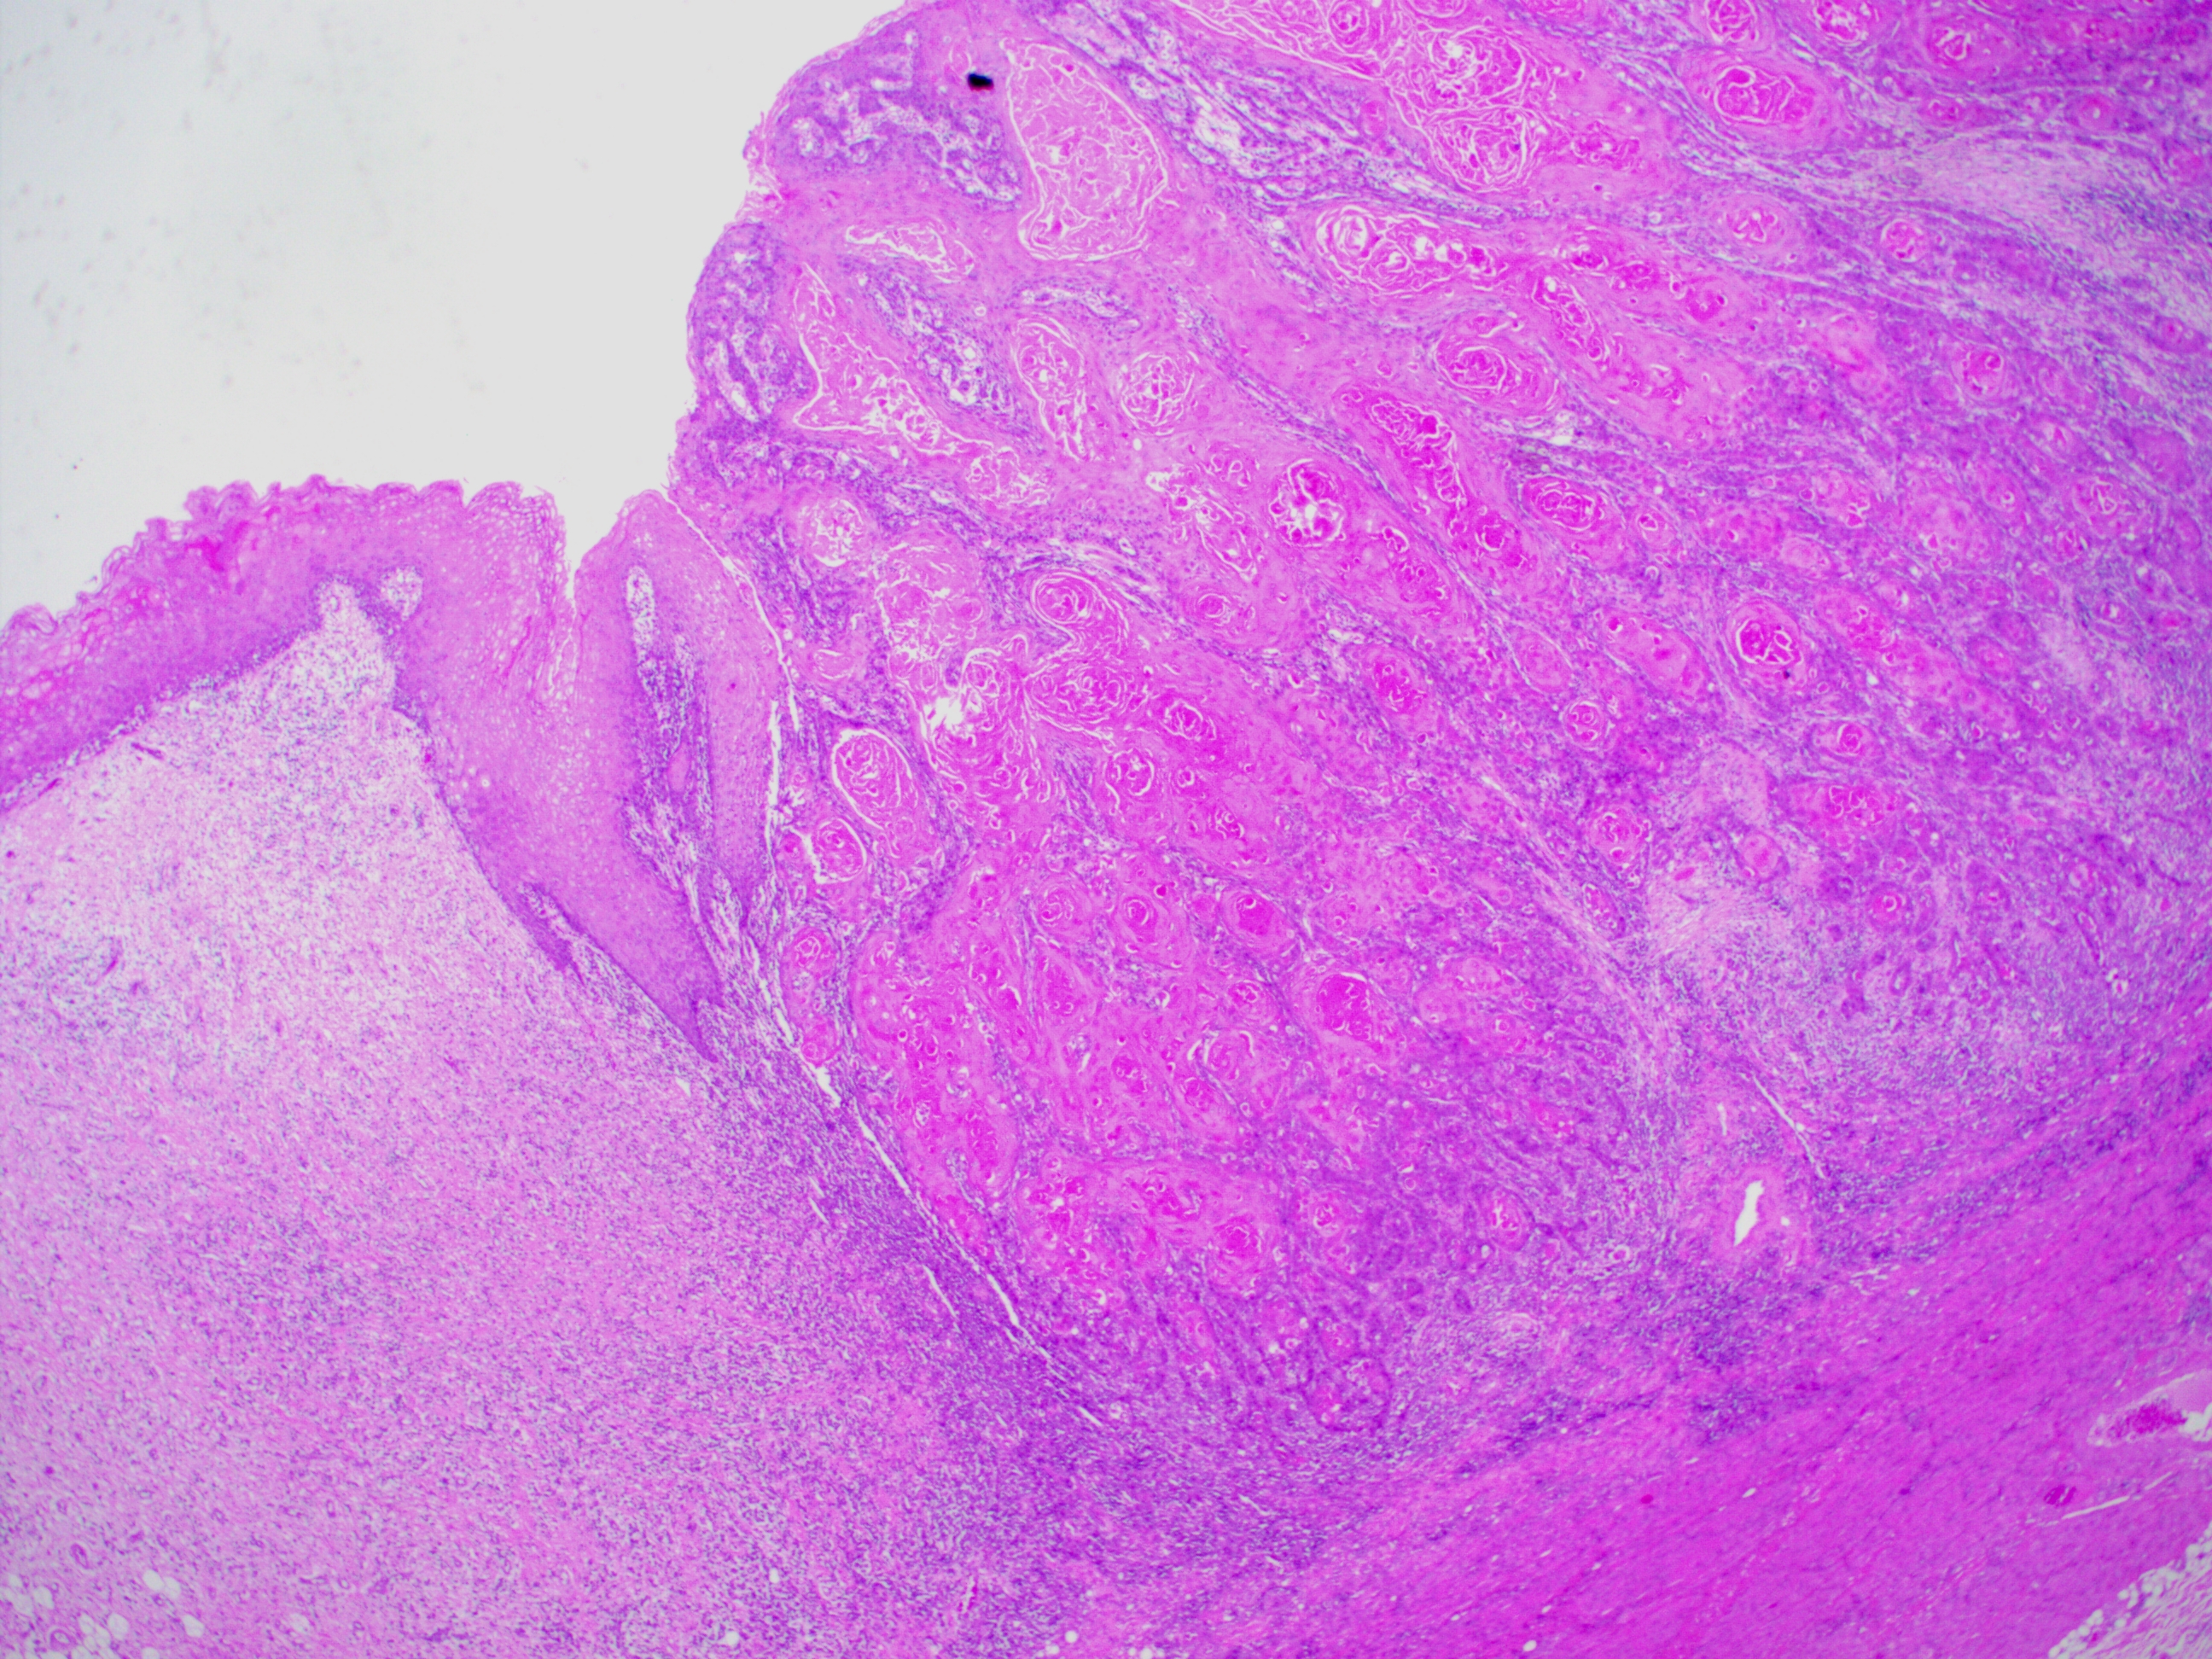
(H&E, total magnification 20×)
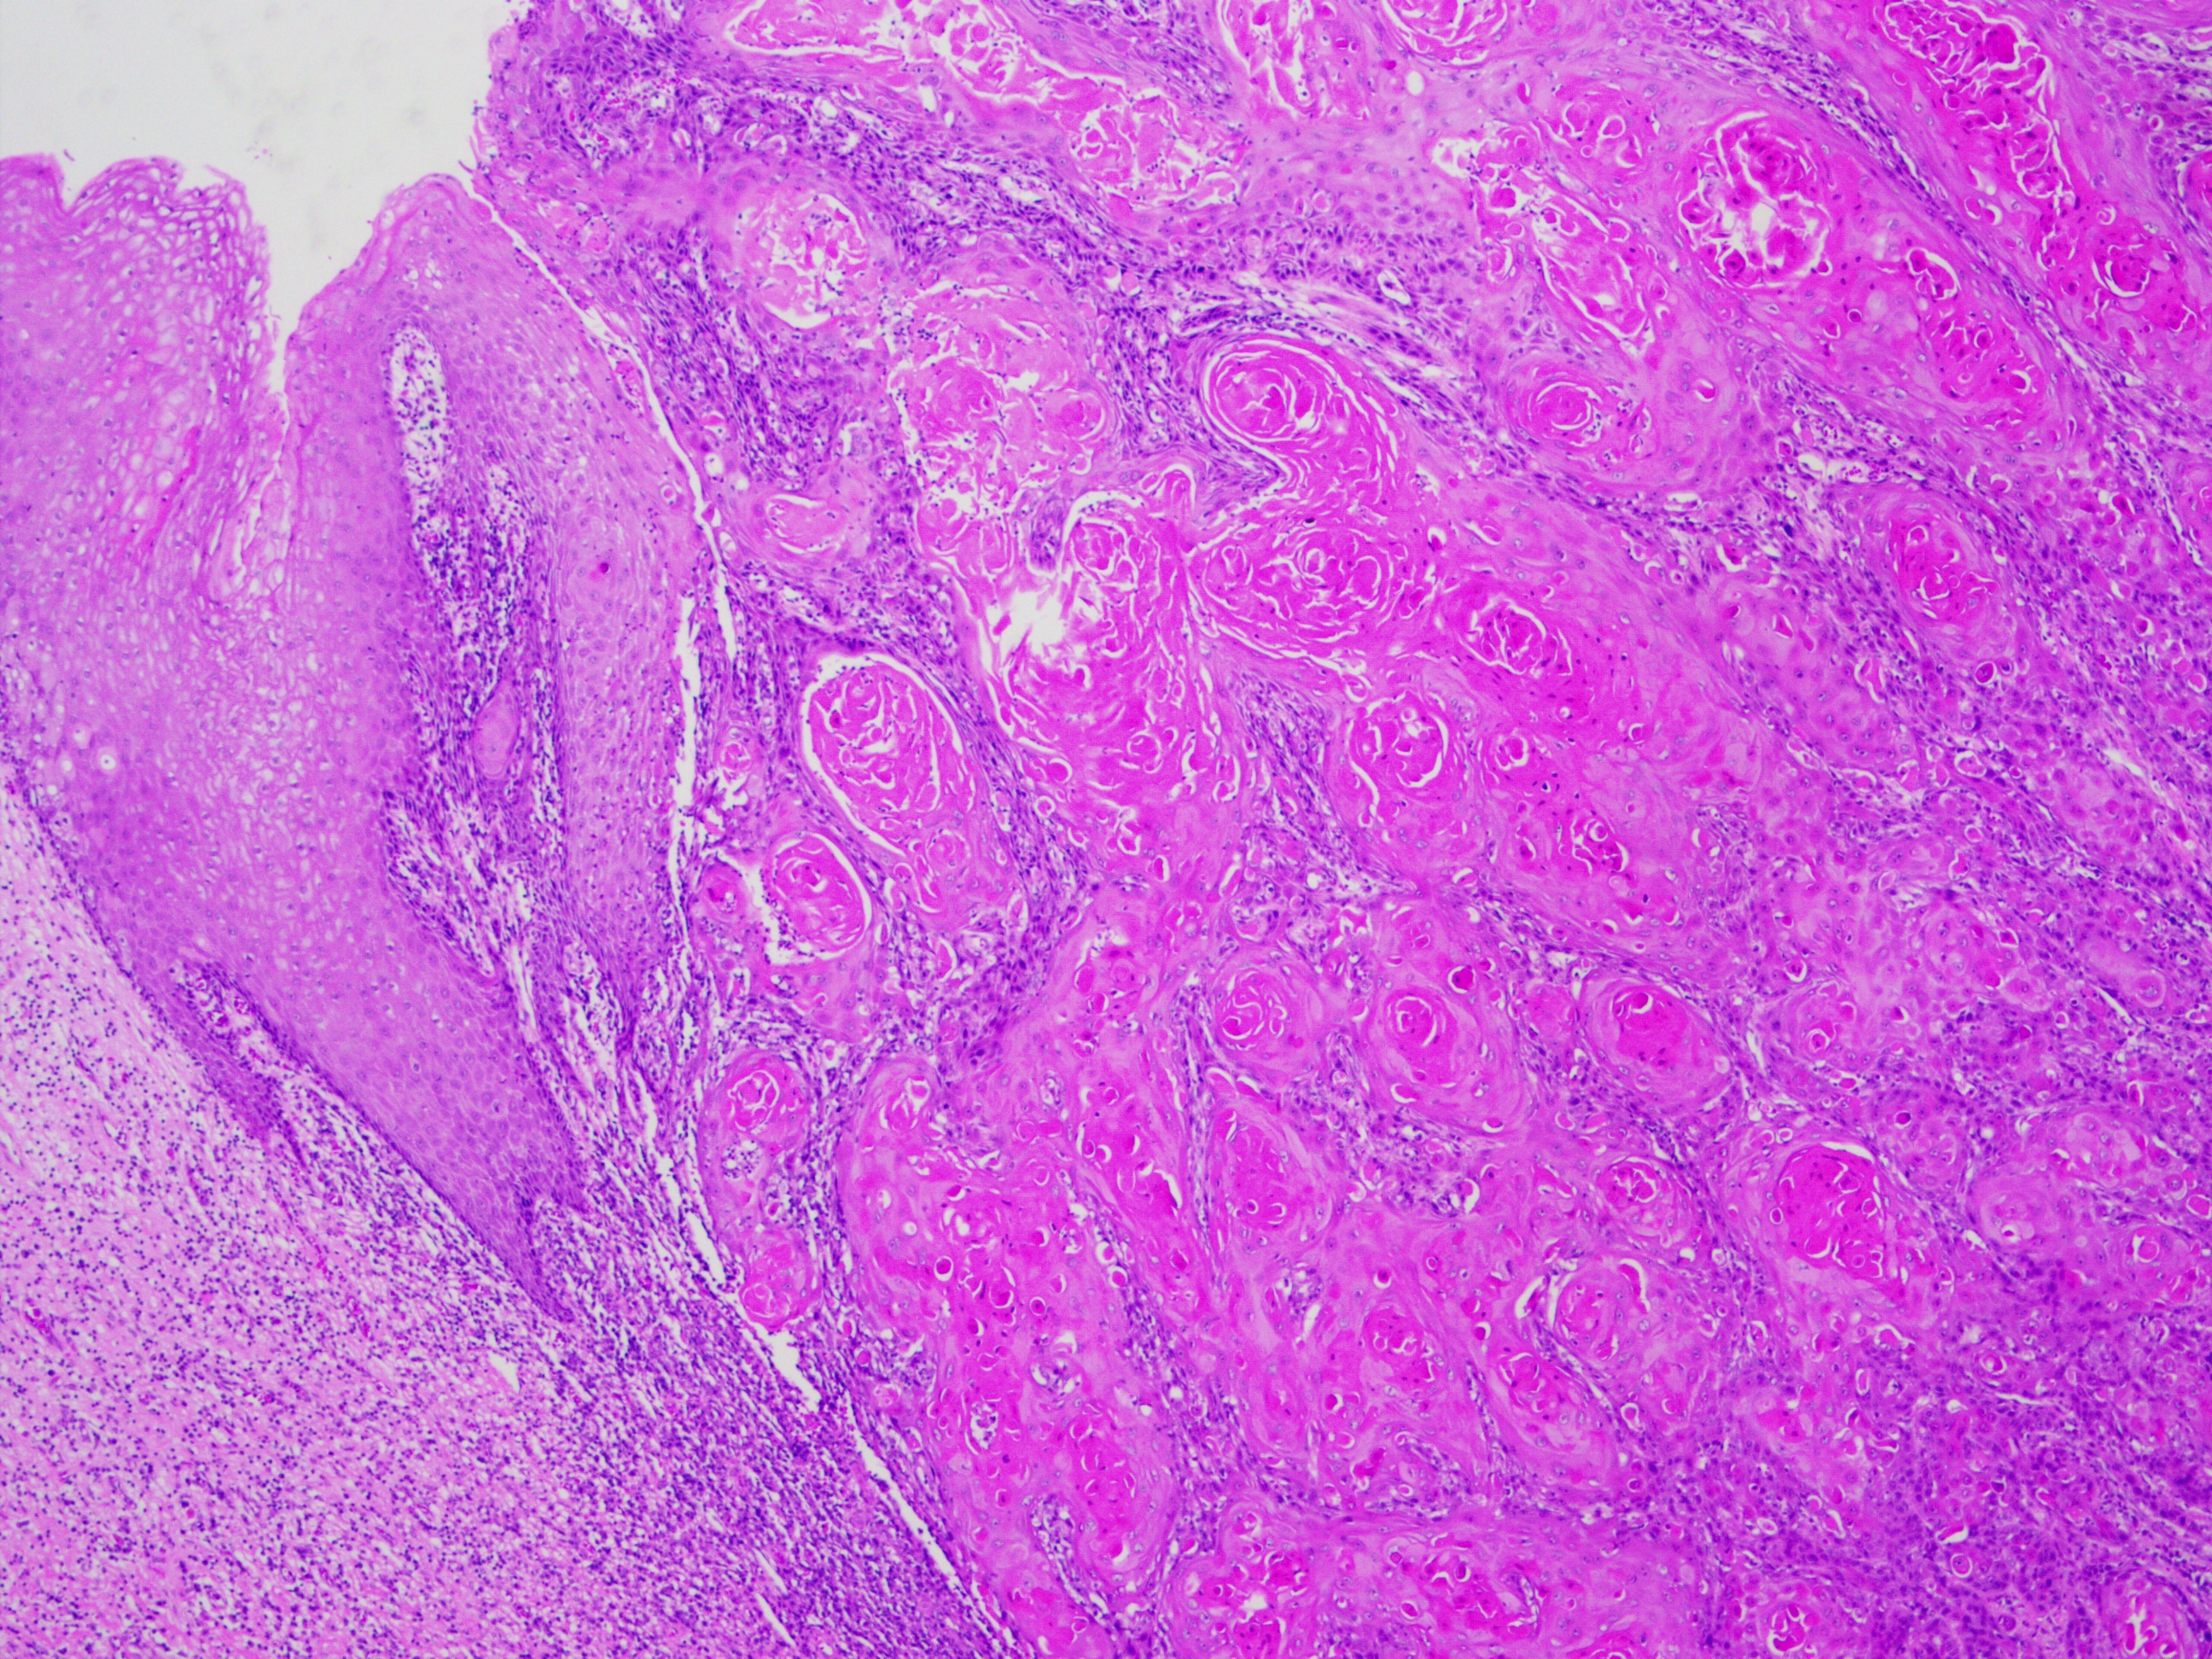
(H&E, total magnification 40×)
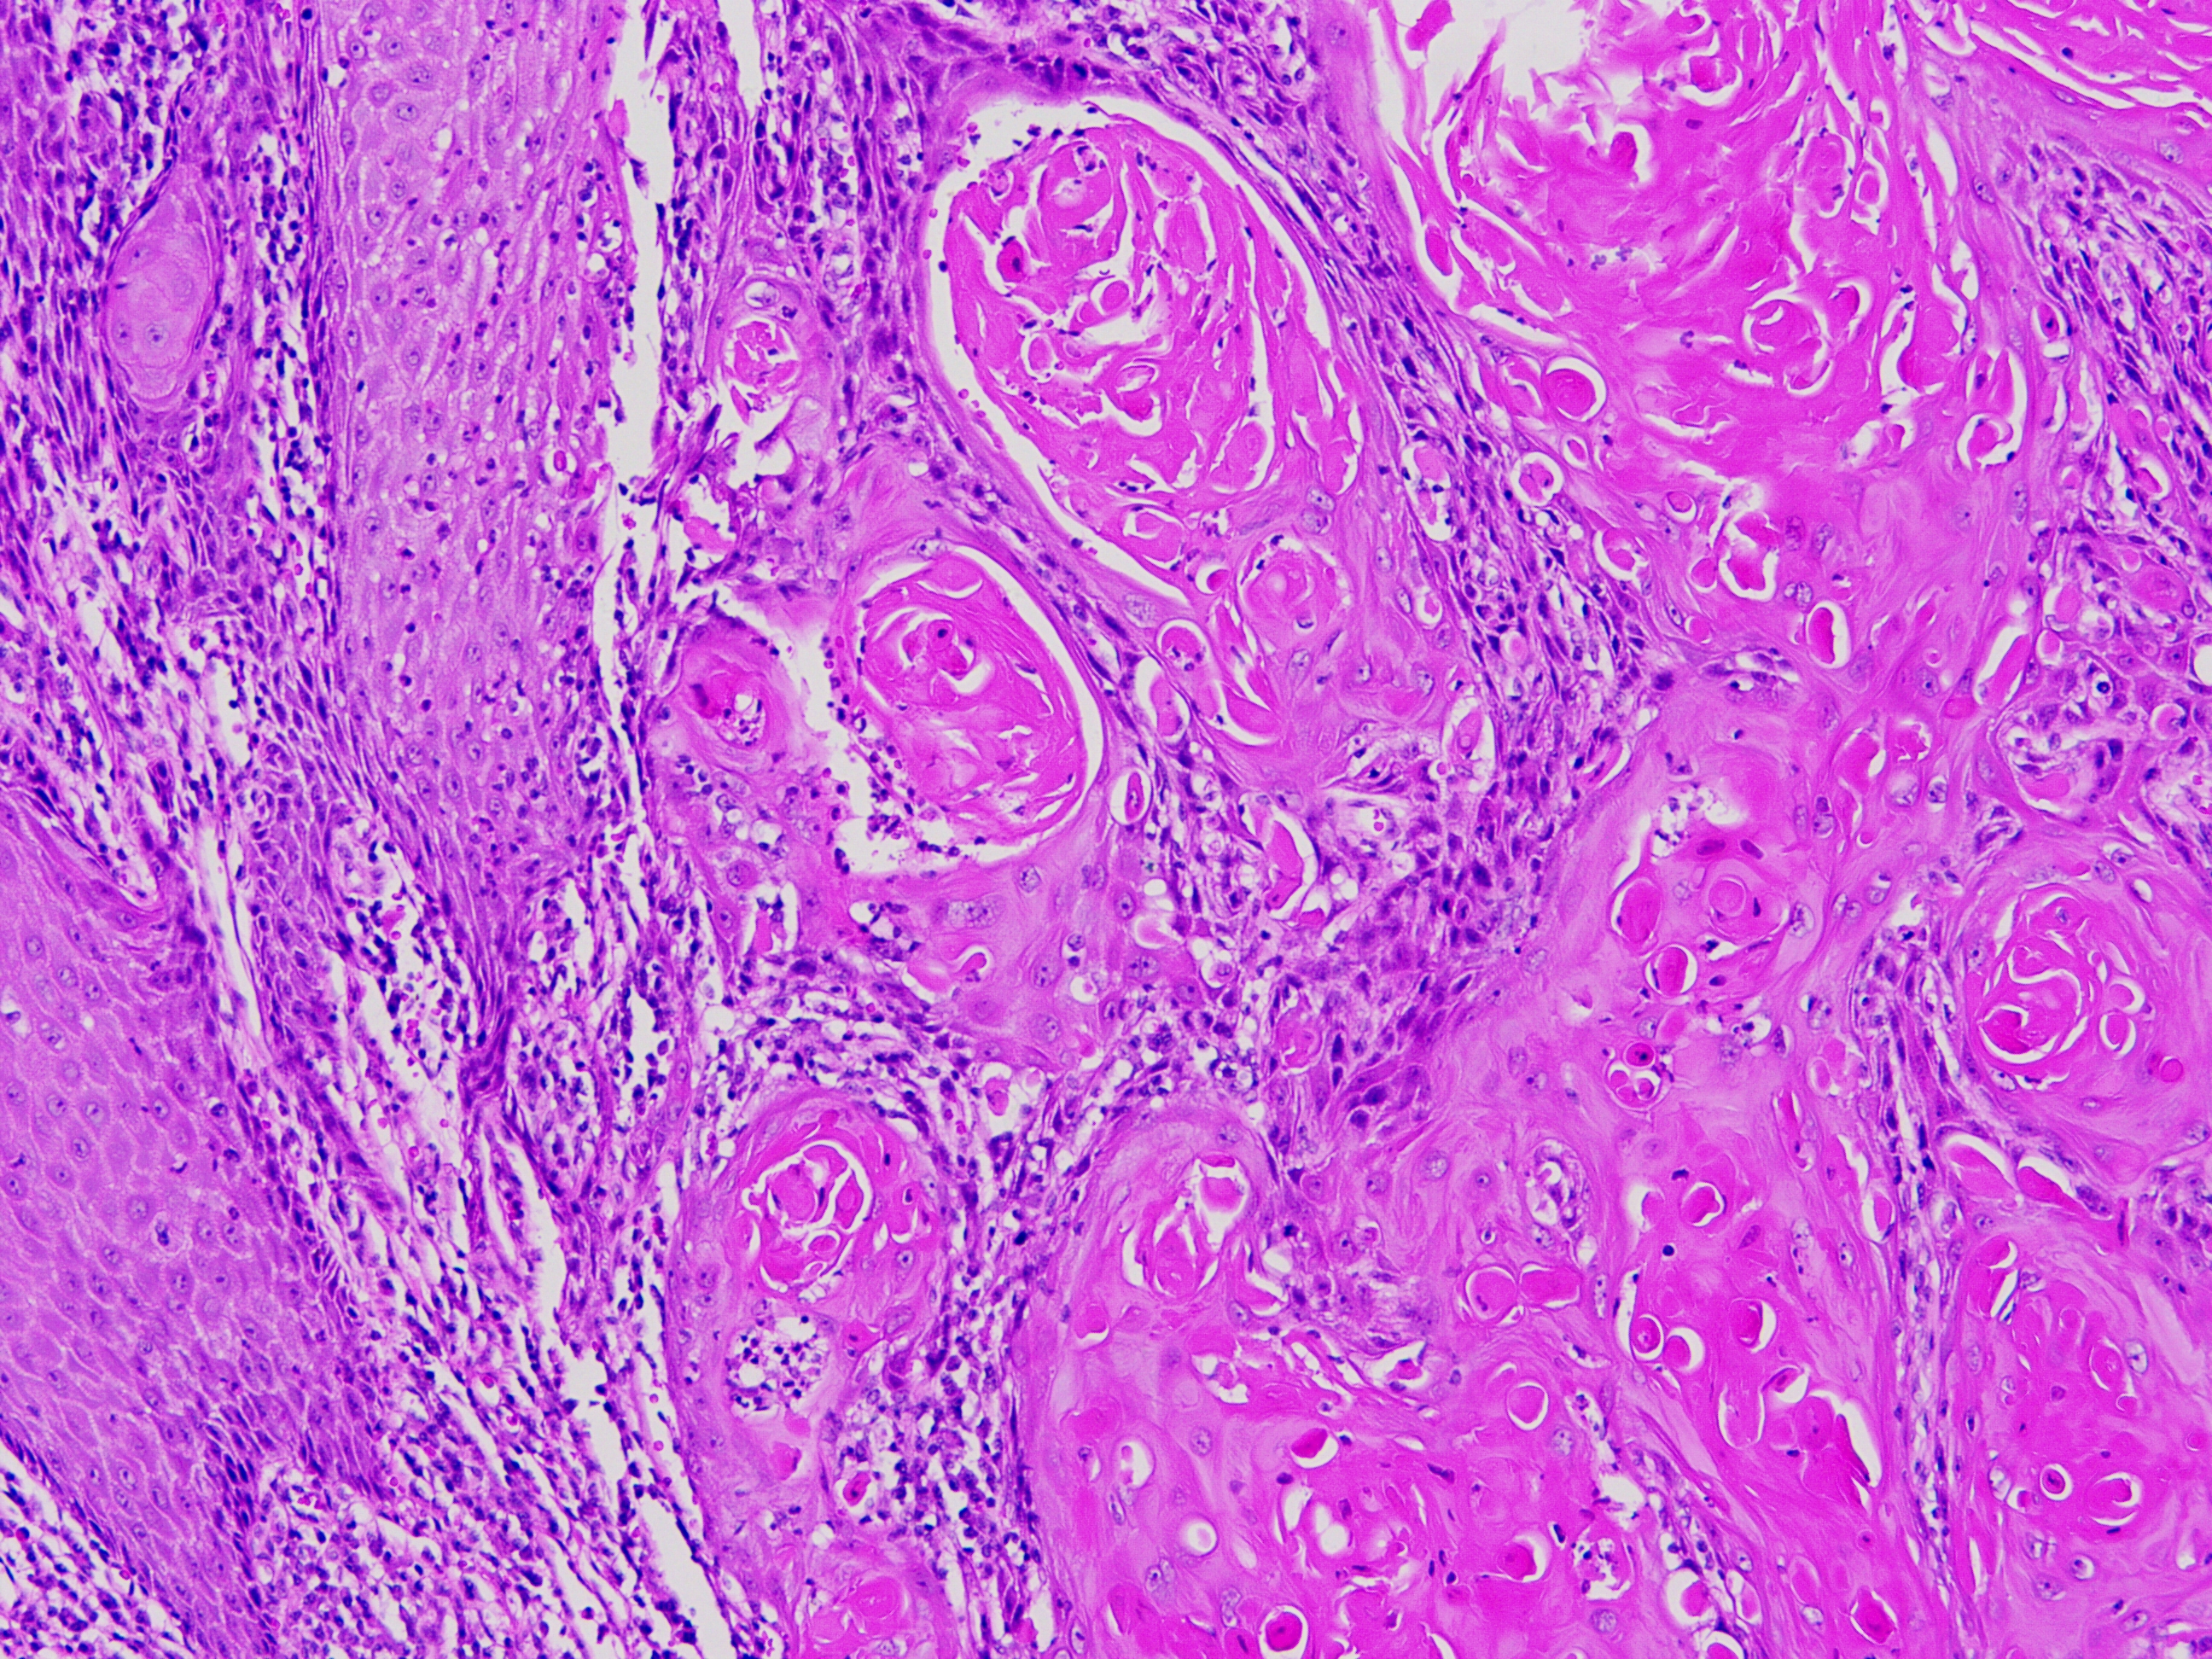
(H&E, total magnification 100×)
Paraffin section from the inner cheek, H&E: three microscope photos from the tumor.
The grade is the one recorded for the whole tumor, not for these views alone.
The tumor was diagnosed as squamous cell carcinoma (SCC), well differentiated.